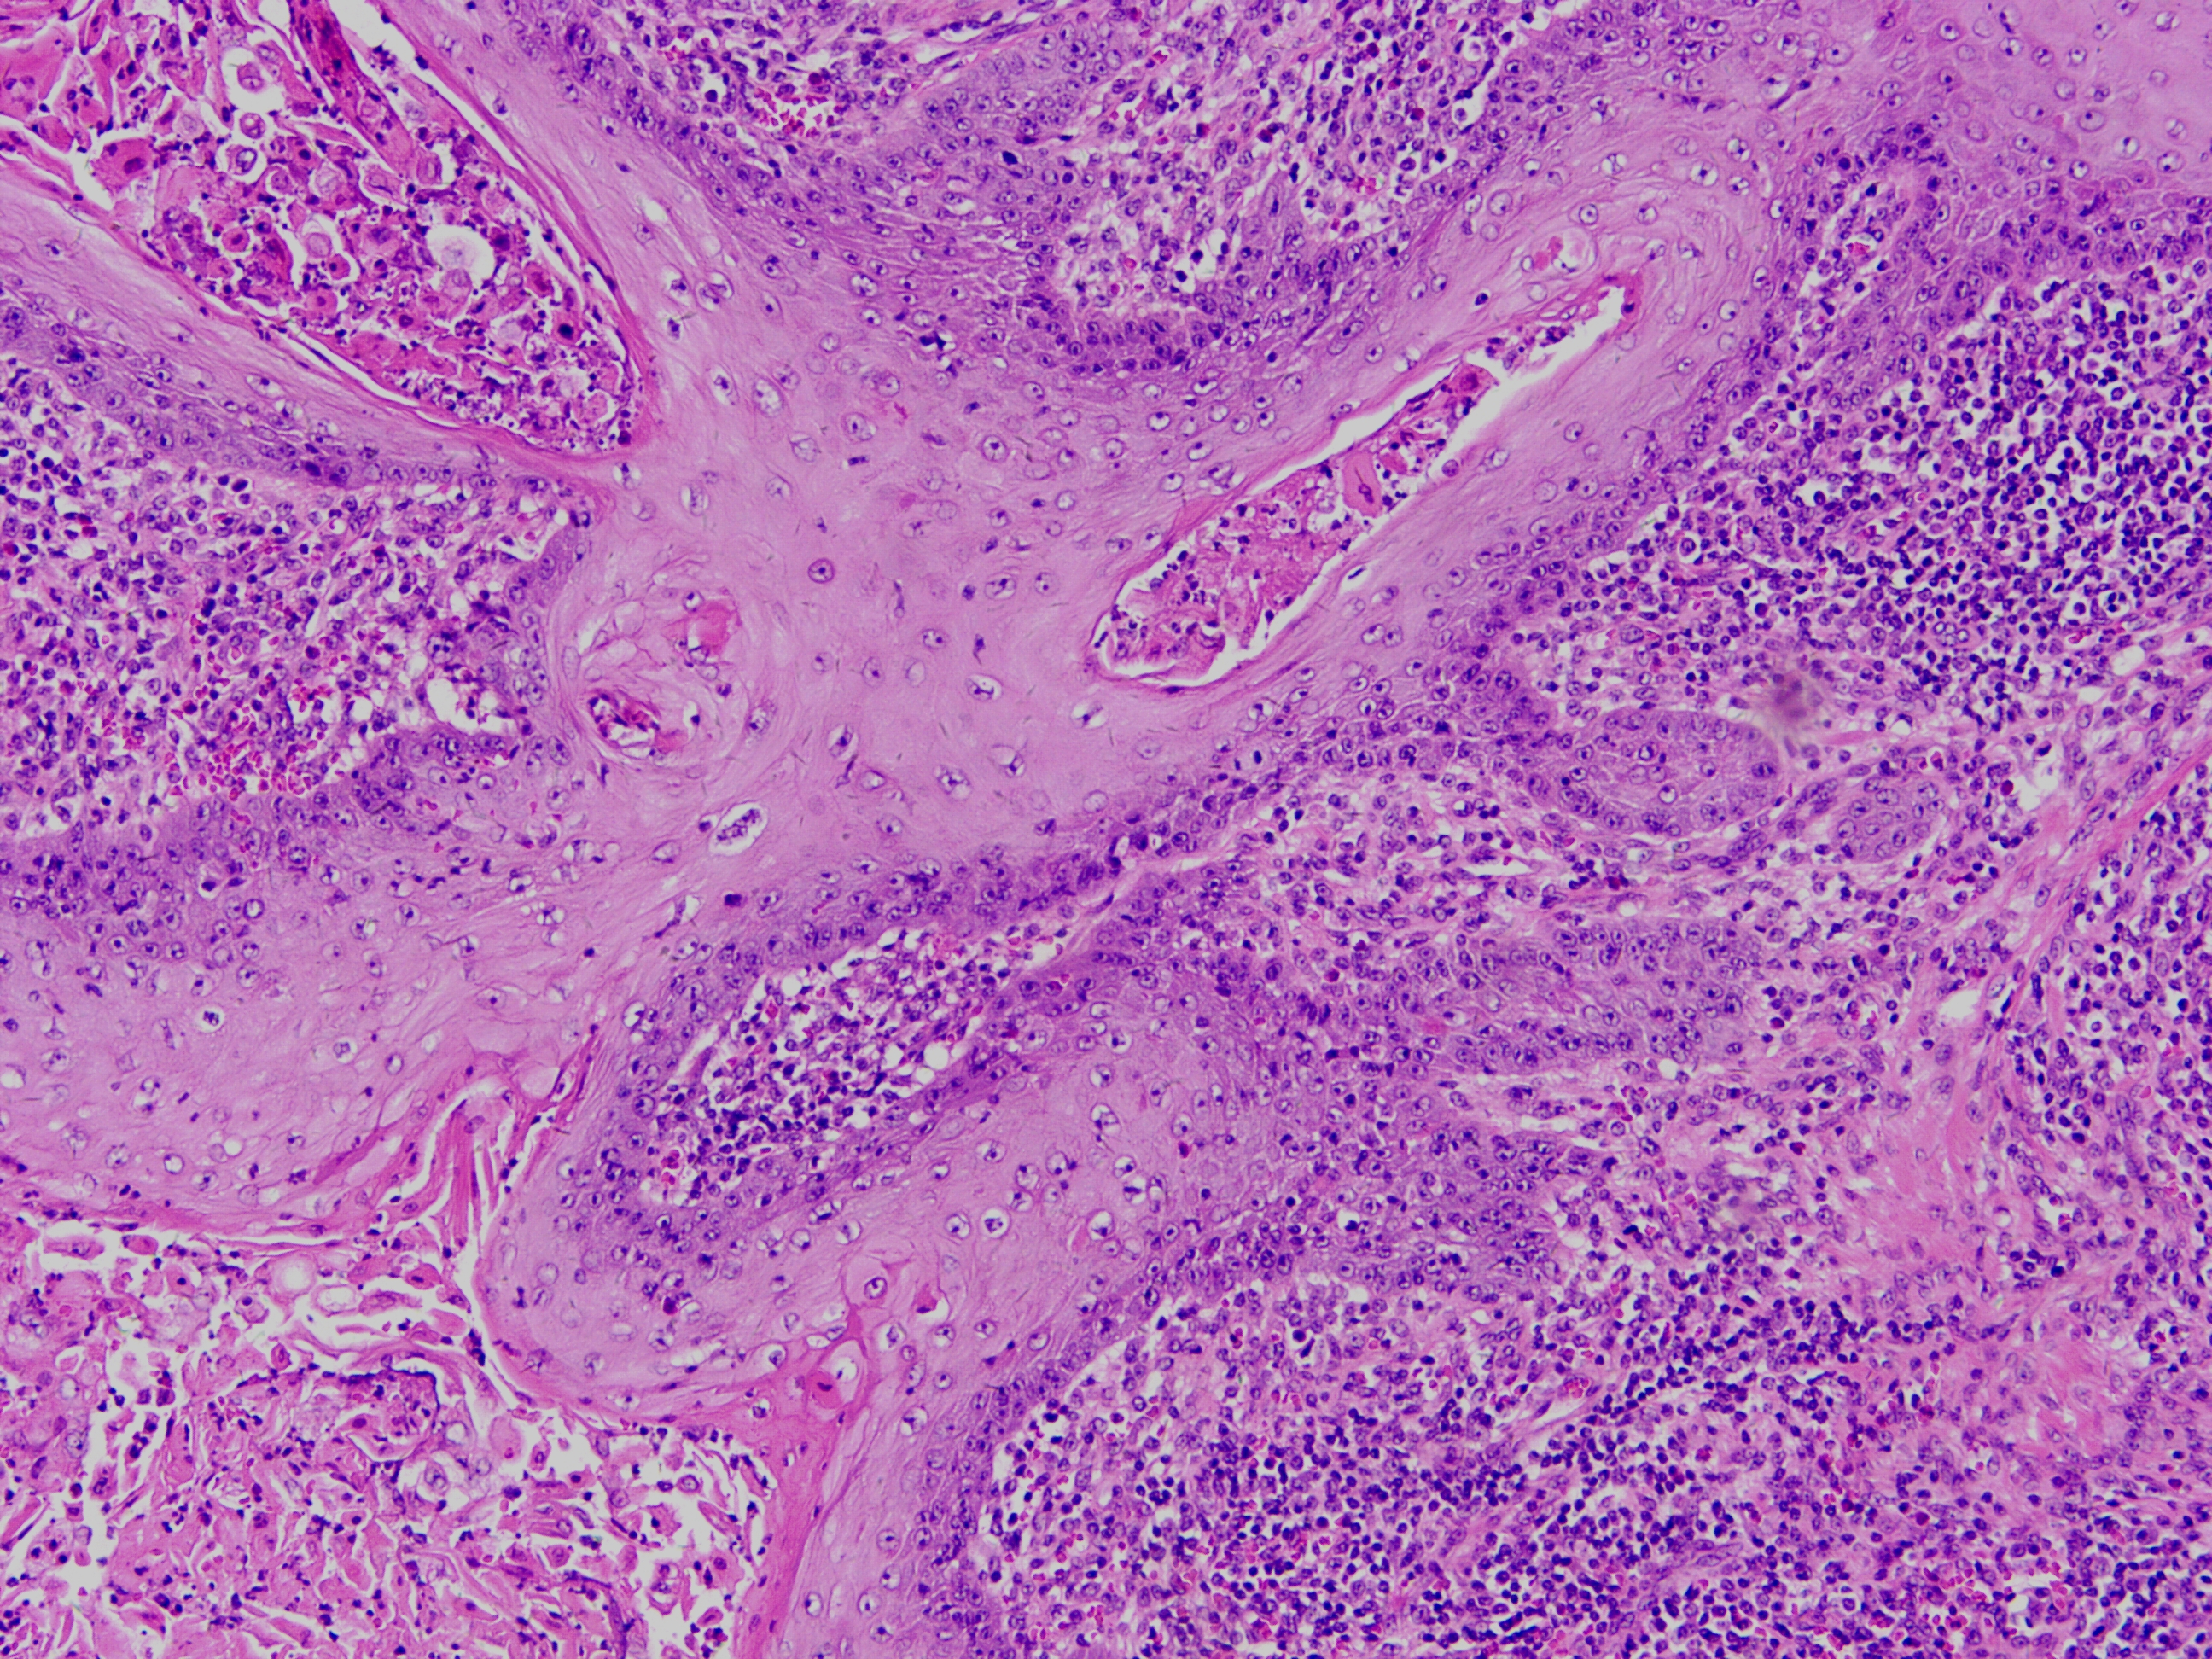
Figure 1. H&E, 10x objective.
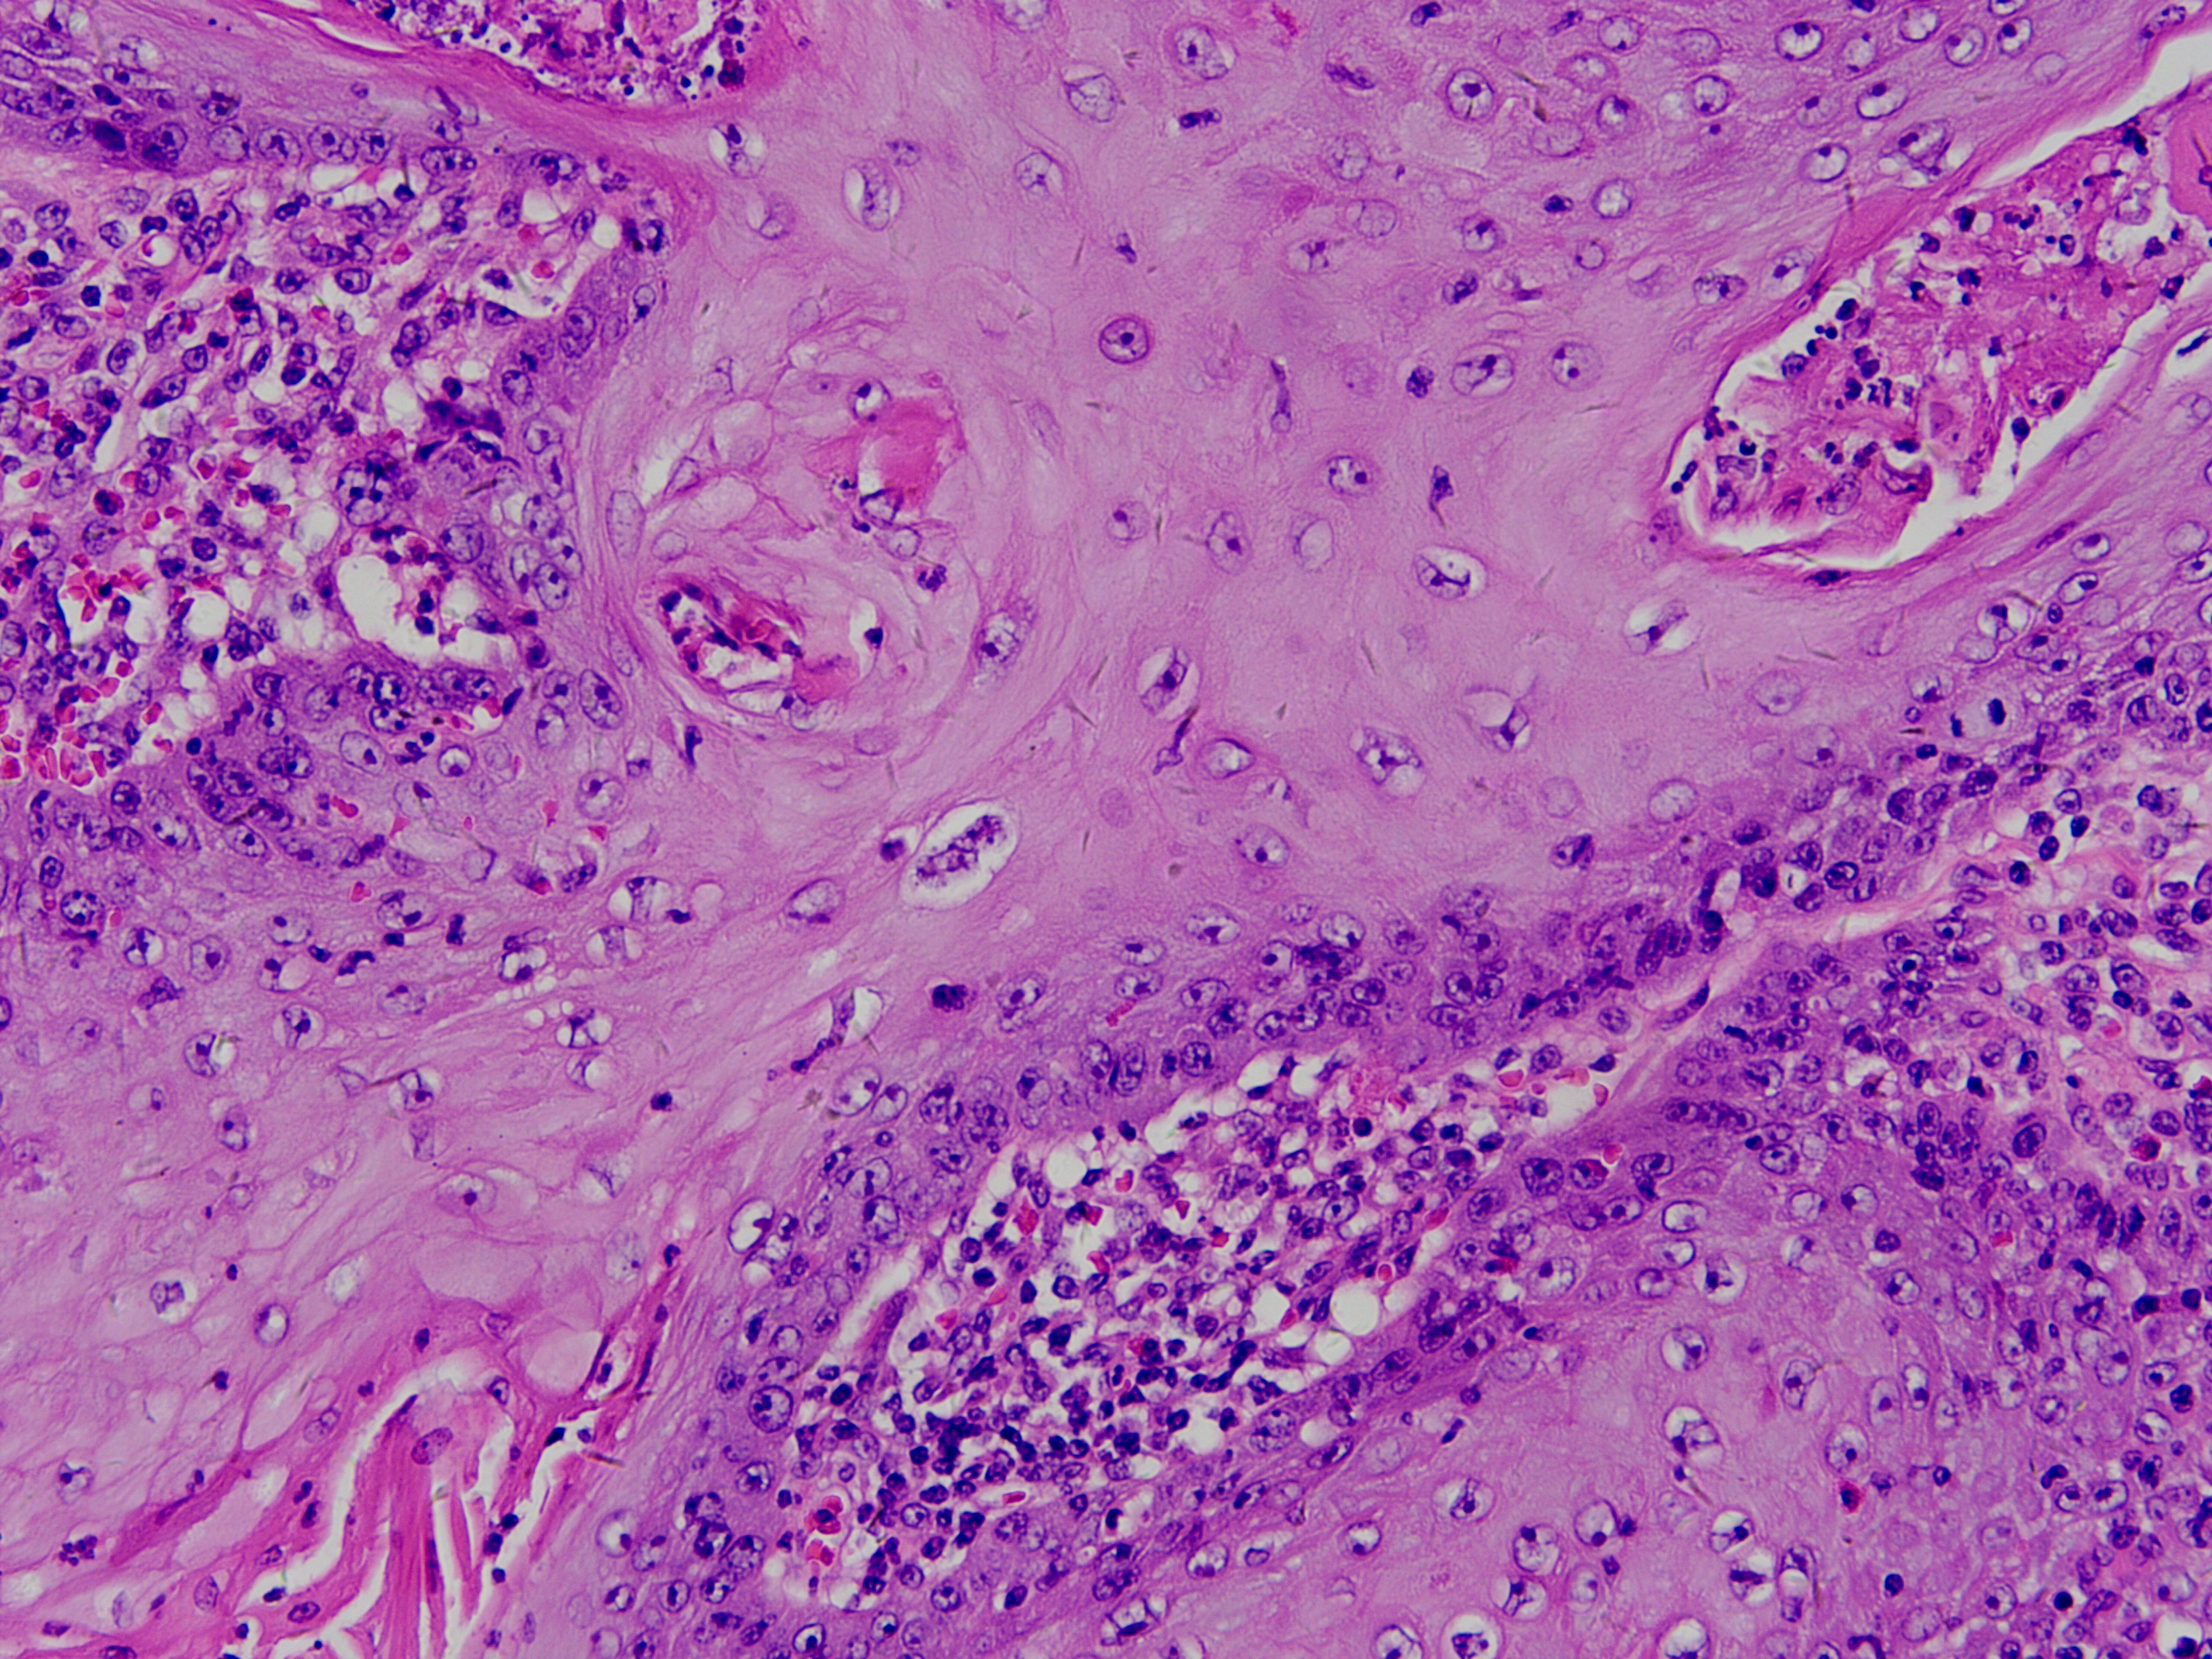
Figure 2. H&E, 20x objective.
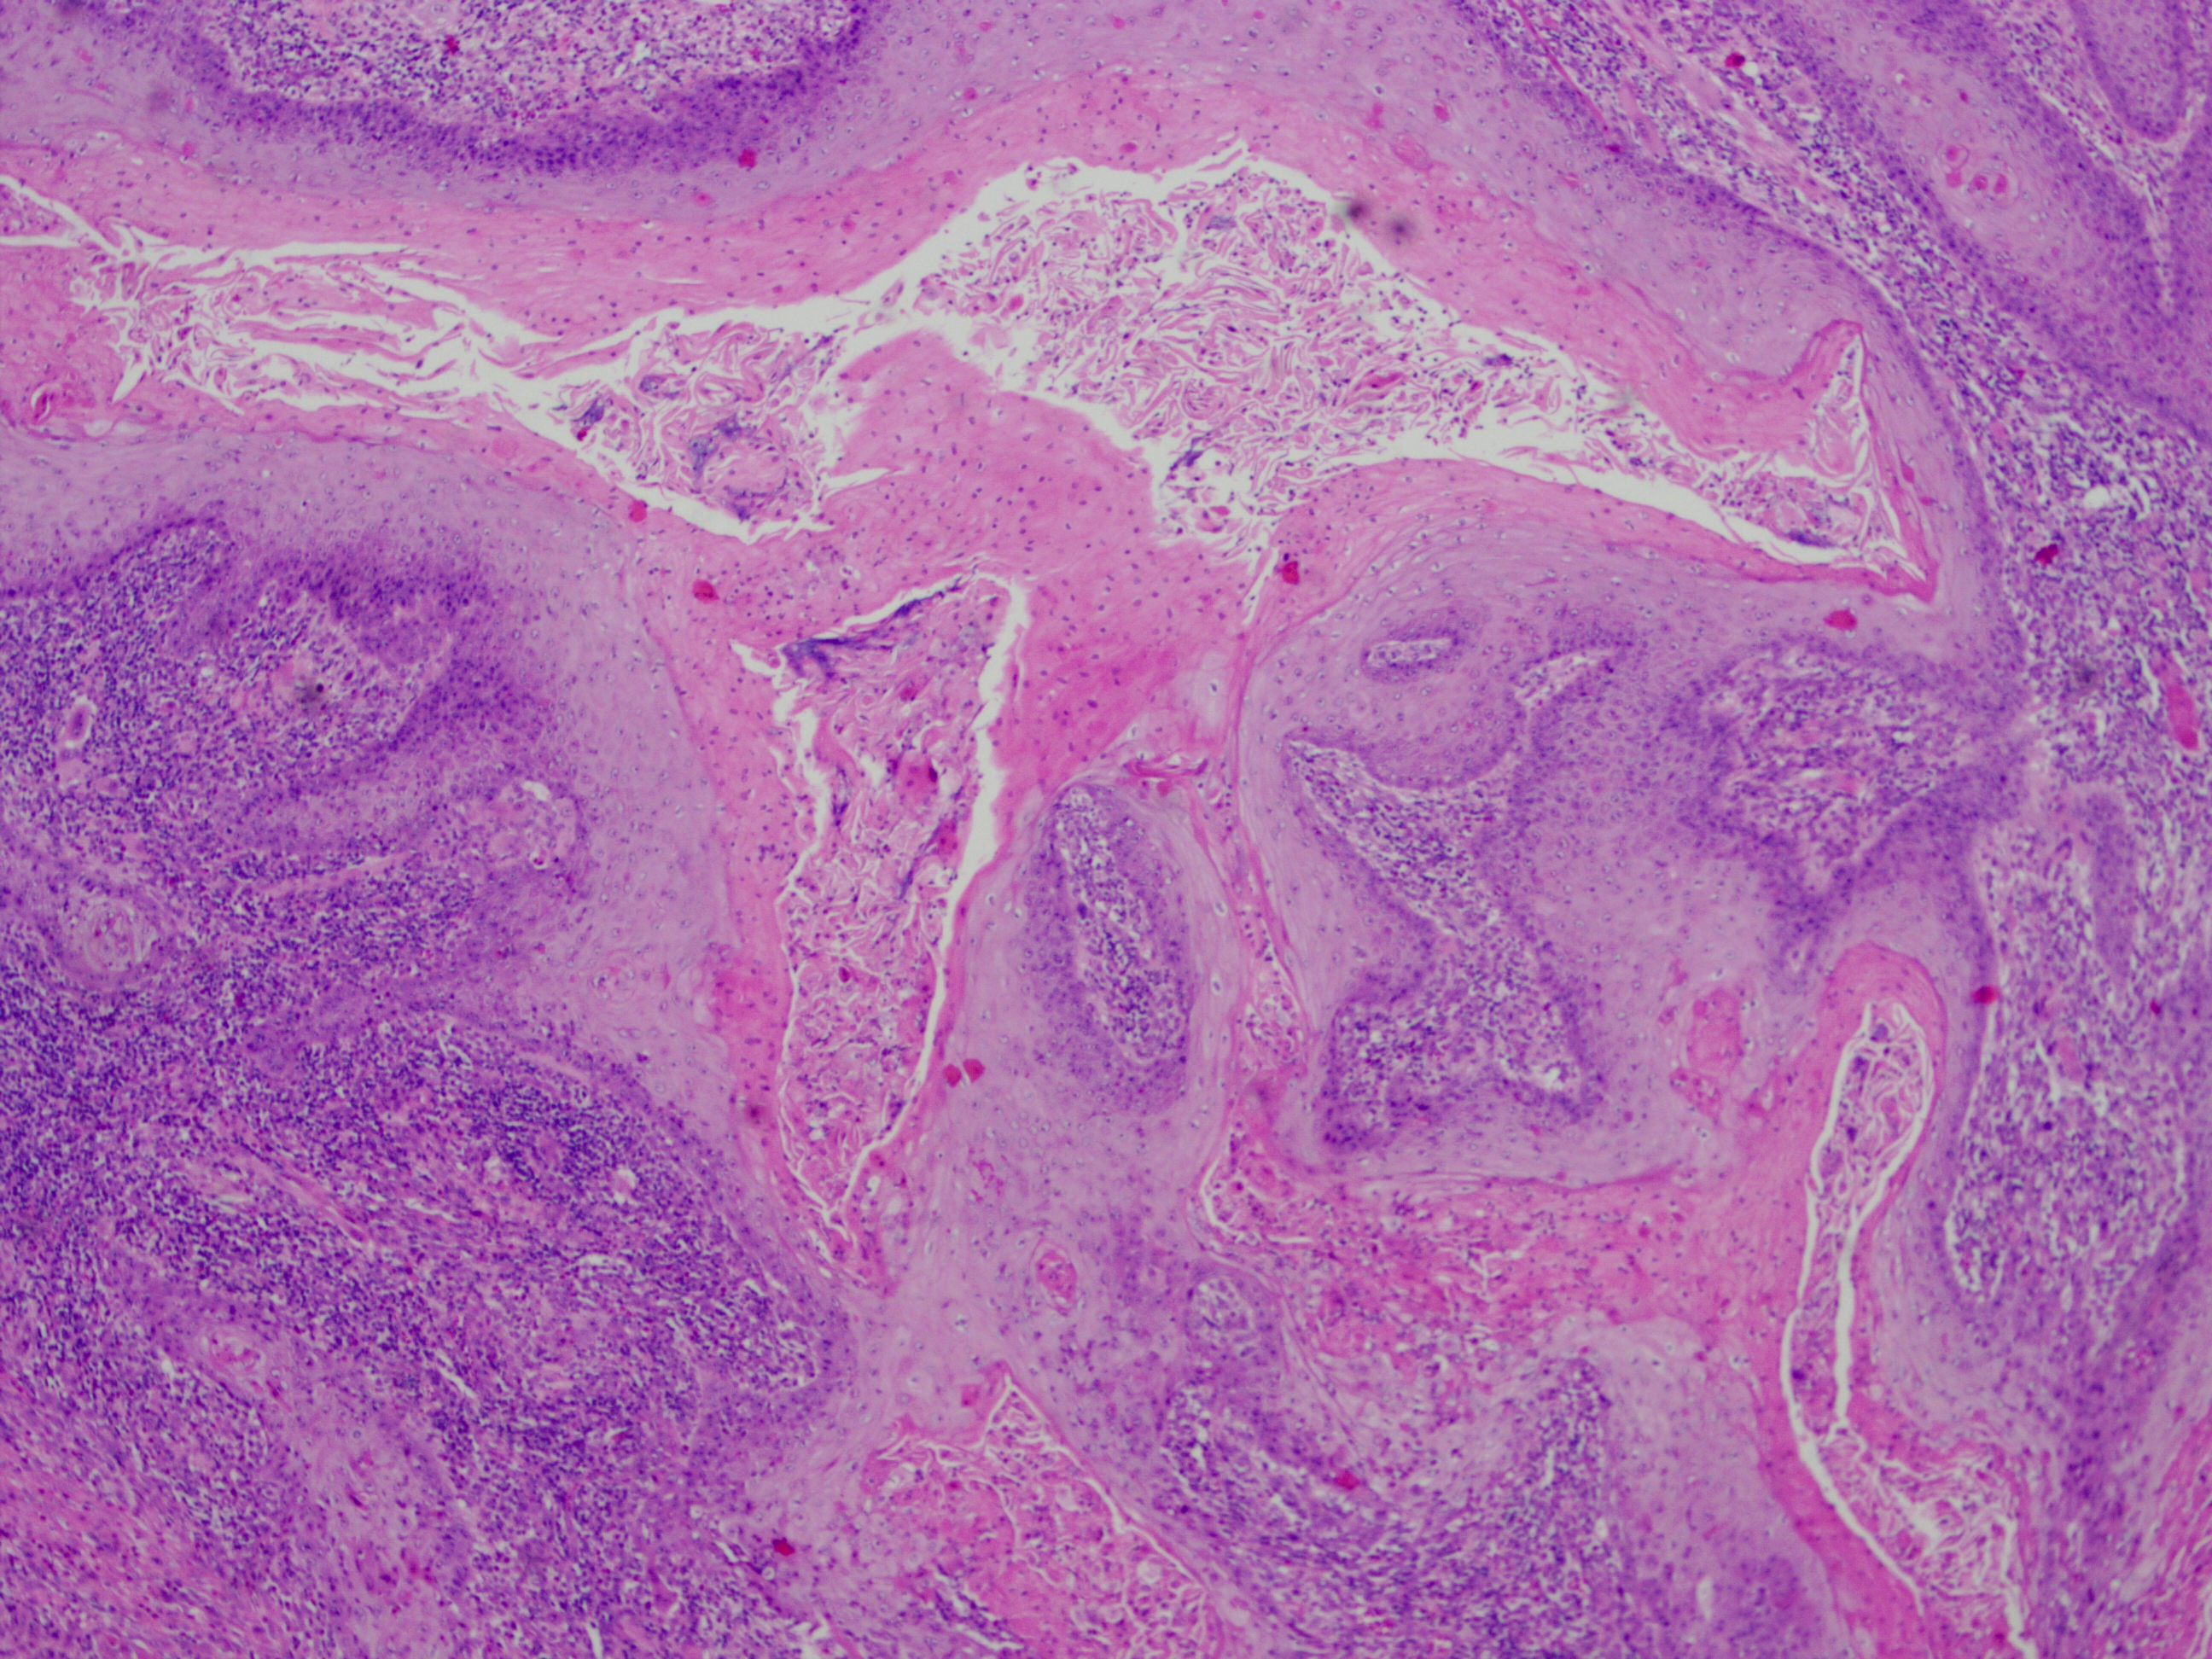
Three microscope photos: a lesion removed from the inner cheek, stained with H&E, showing the central part of the tumor.
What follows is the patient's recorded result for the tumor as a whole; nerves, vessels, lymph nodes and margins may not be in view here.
Pathology gave a diagnosis of moderately differentiated squamous cell carcinoma (G2). There is no record of vascular invasion, perineural invasion or regional lymph node metastasis. The surgical margin was clear of tumor.